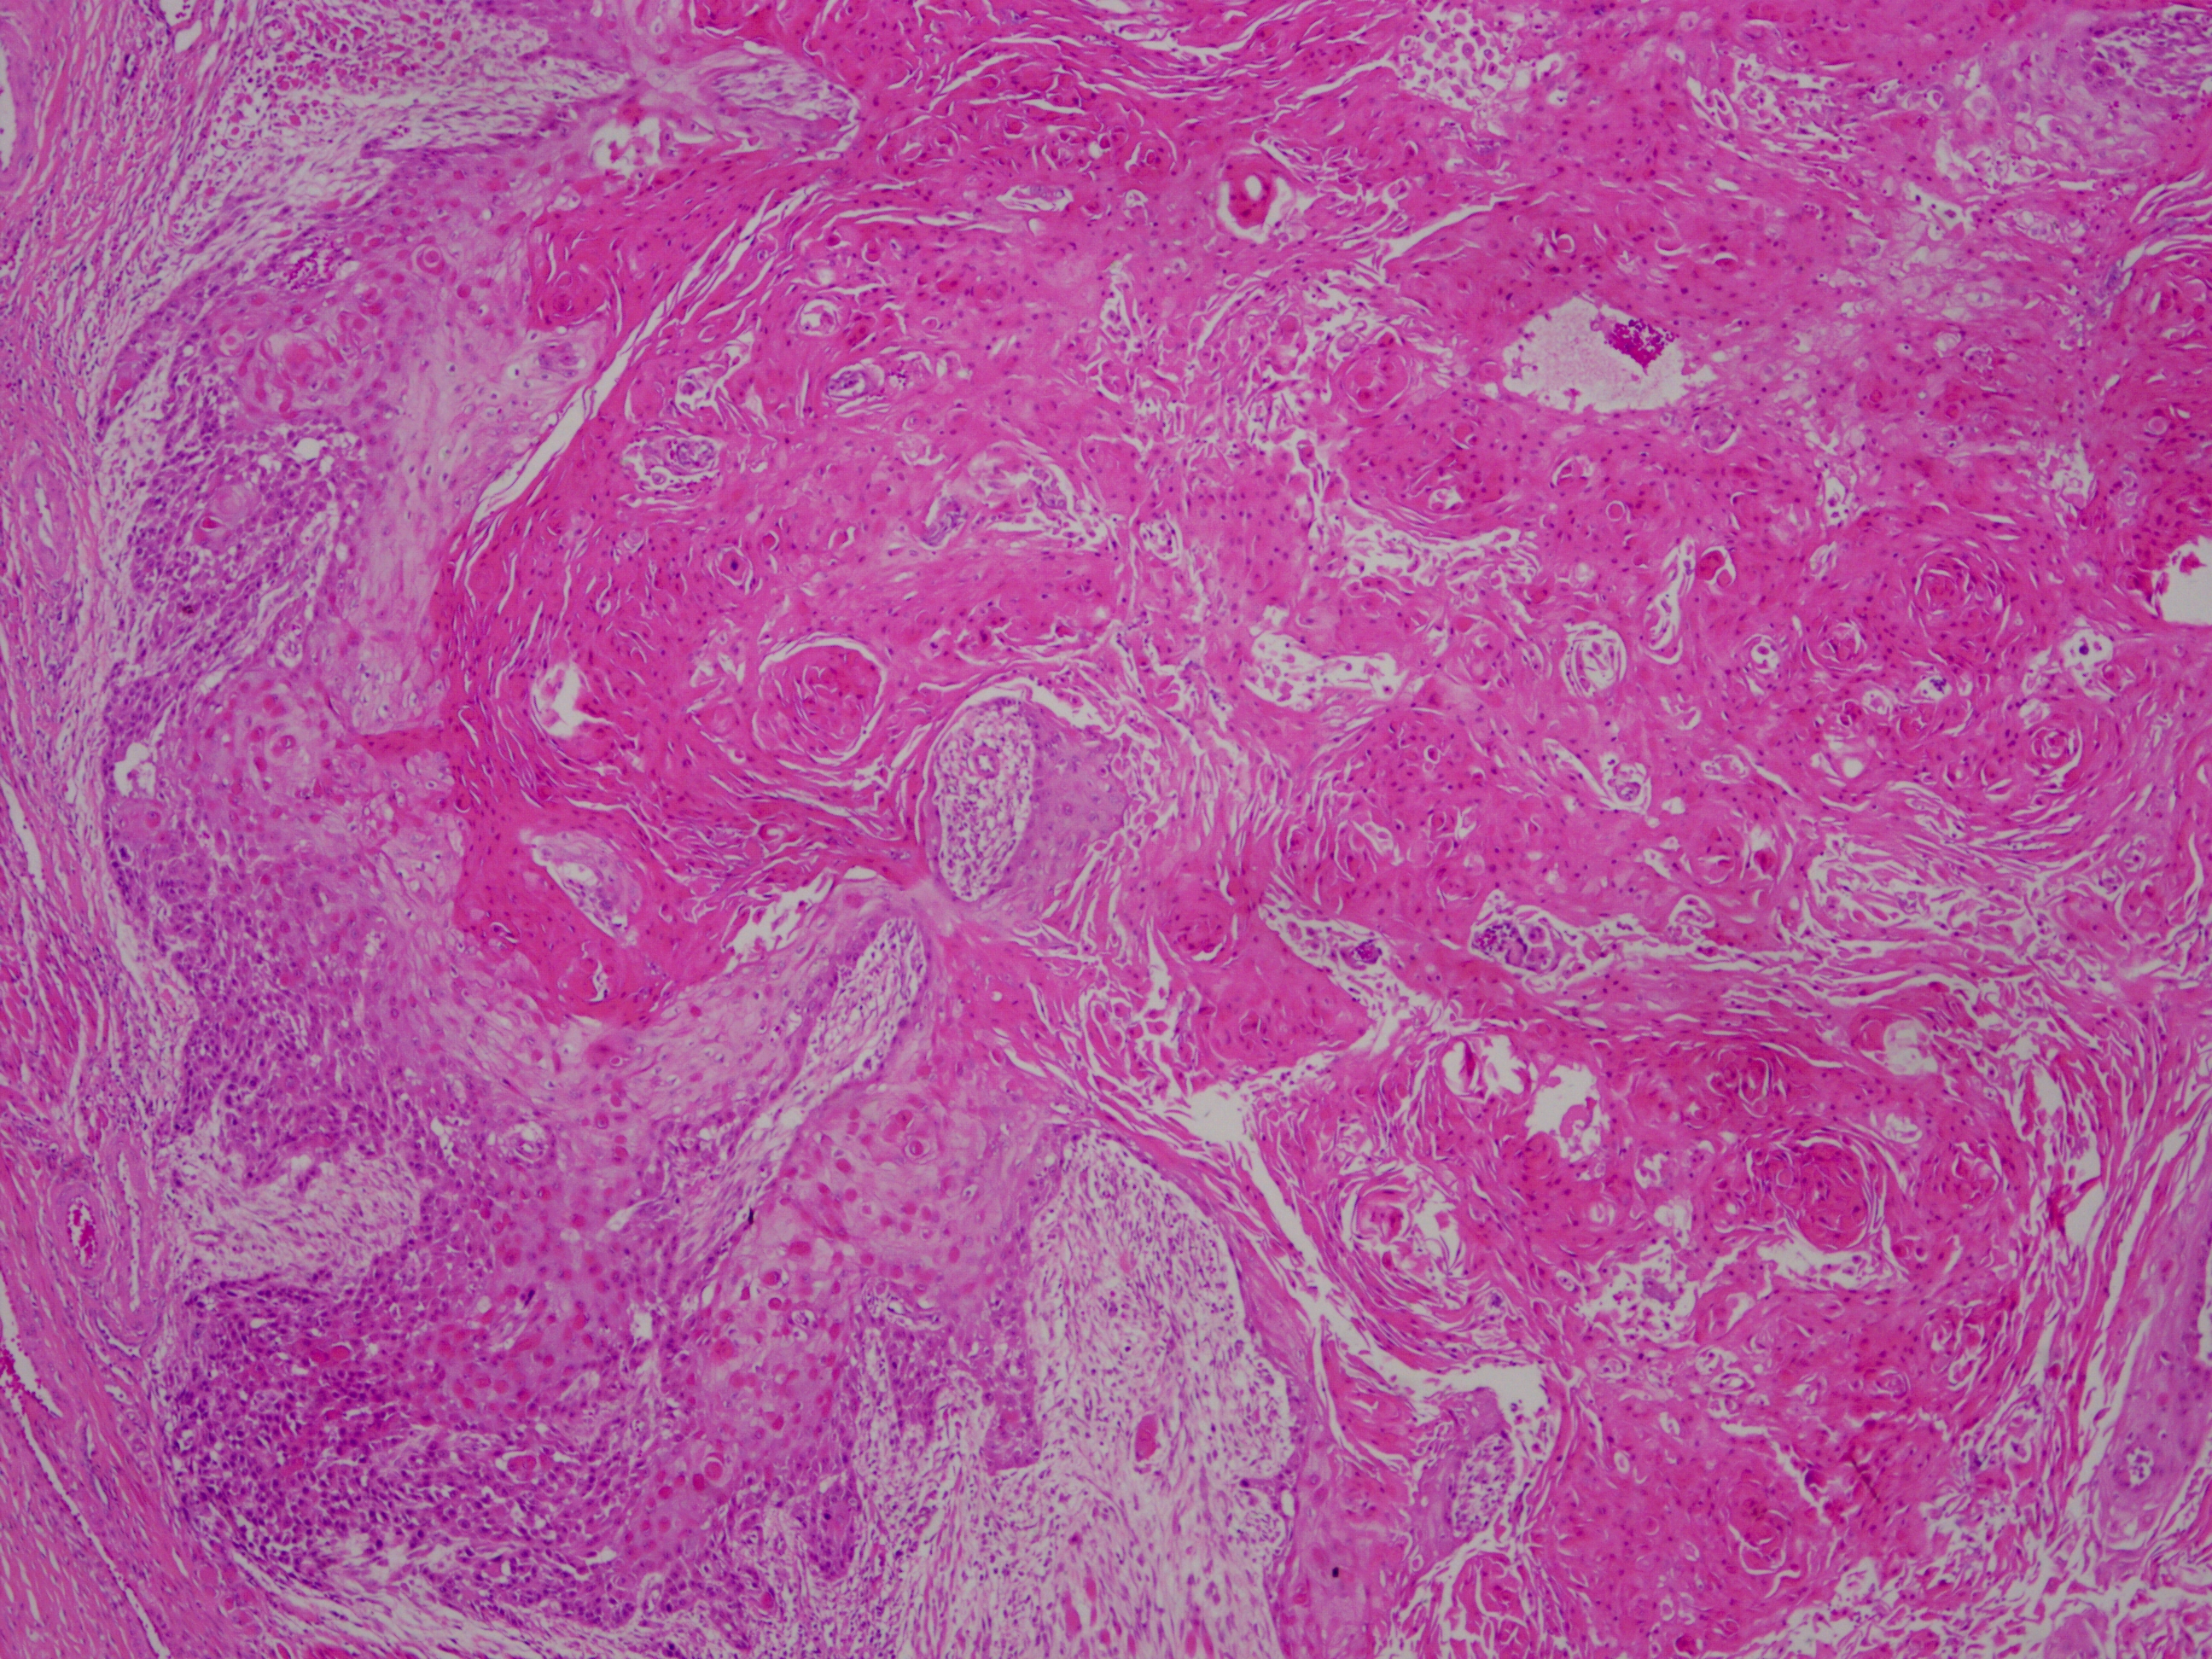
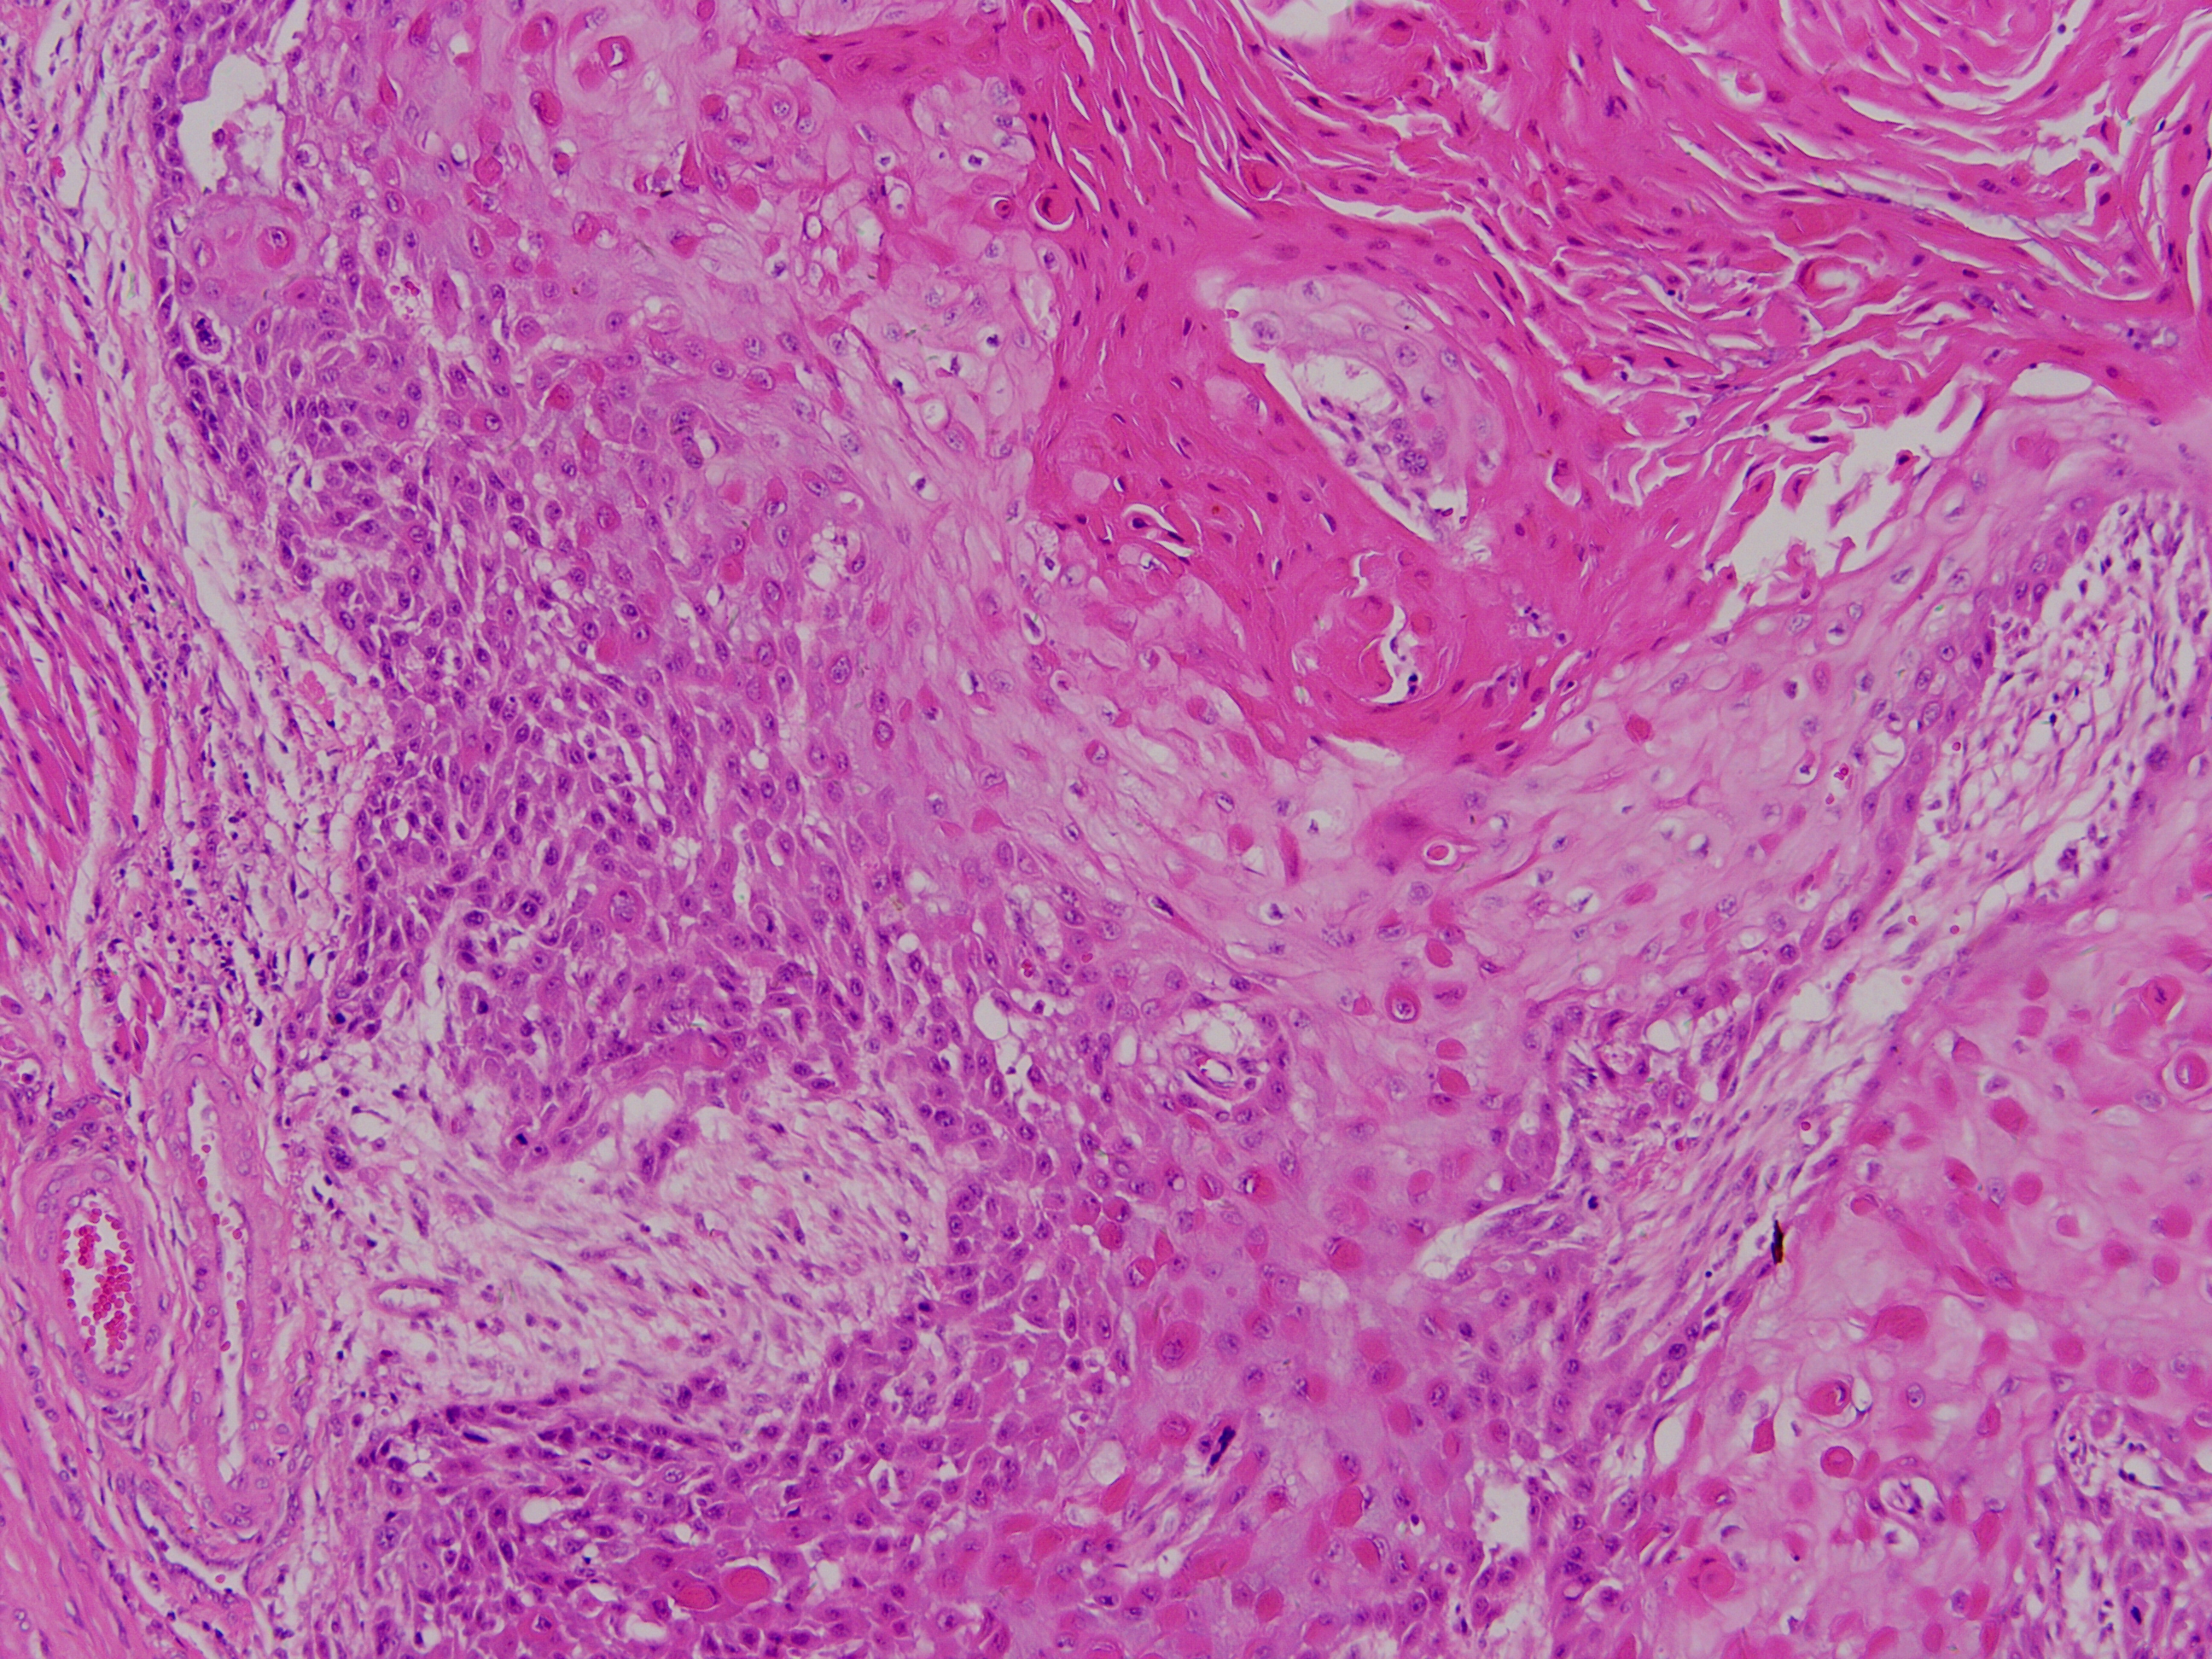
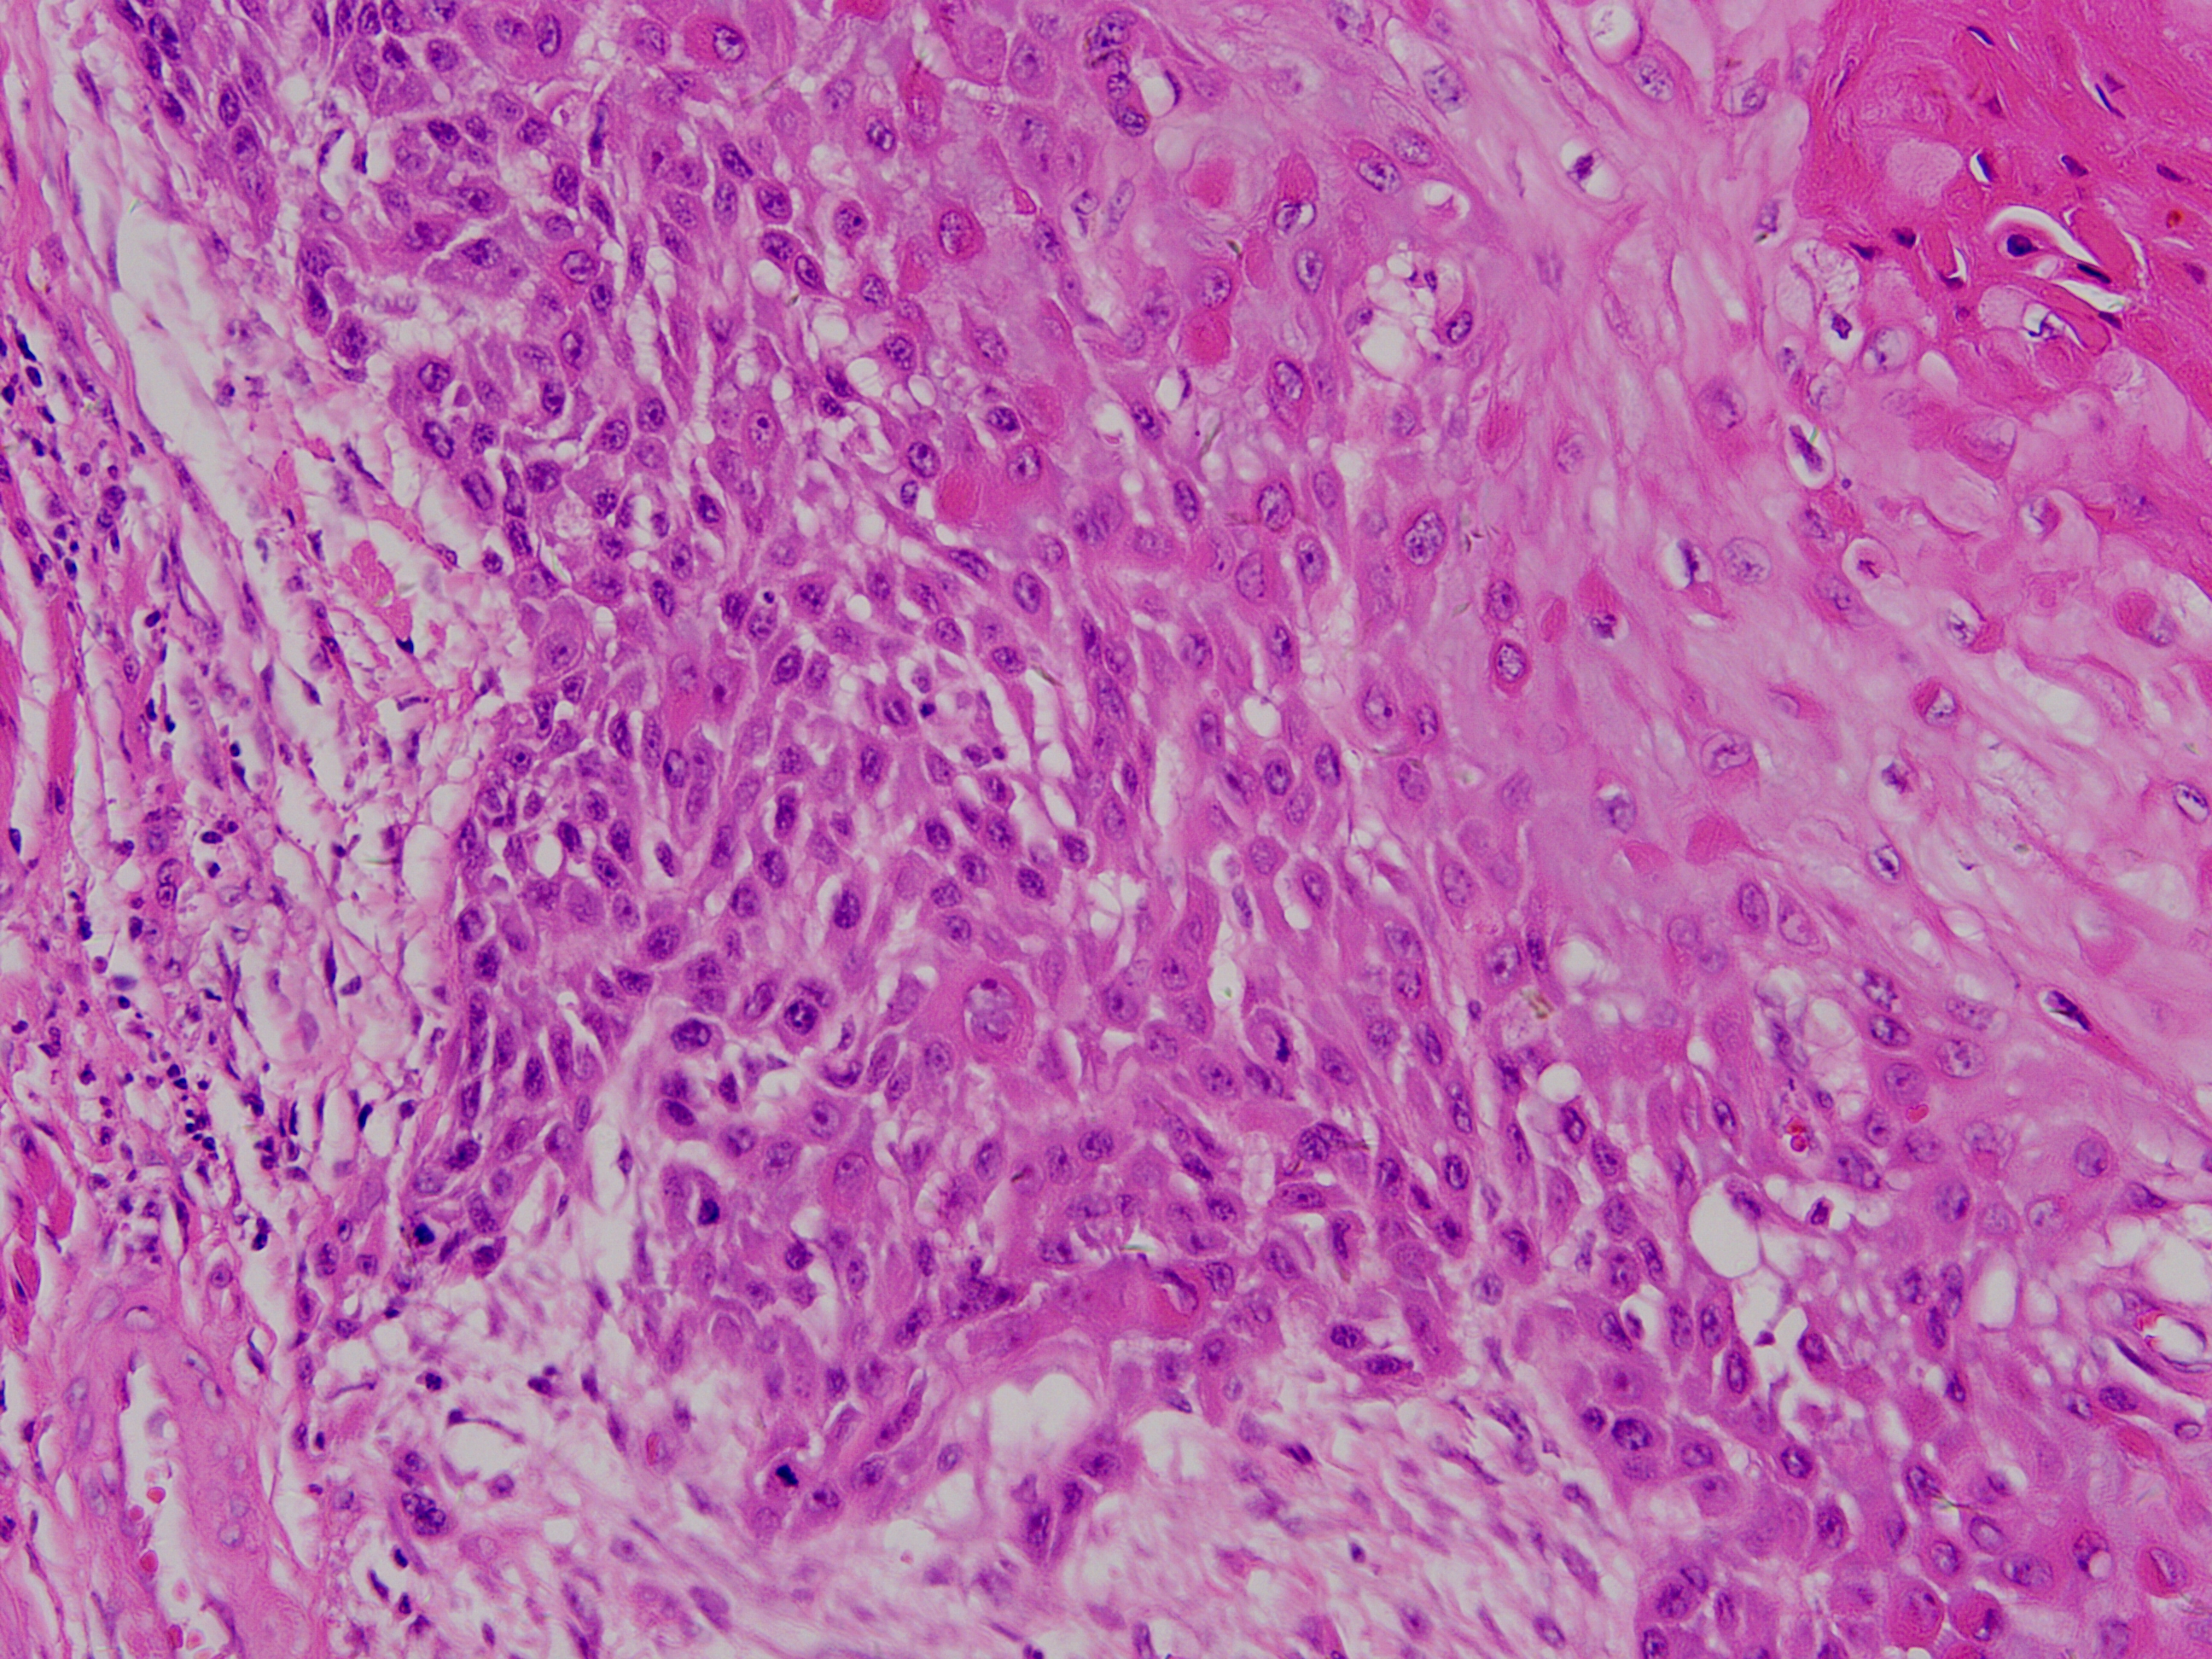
H&E-stained tissue from a patient who had surgery for a lesion of the tongue. The photos show the tumor core with objectives of 4×, 10× and 20×, in that order.
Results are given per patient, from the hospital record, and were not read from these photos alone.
The tumor was diagnosed as oral squamous cell carcinoma, well differentiated. The record also documents perineural invasion and lymph node metastasis. The record shows no vascular invasion. The record gives the resection margin as clear of tumor.